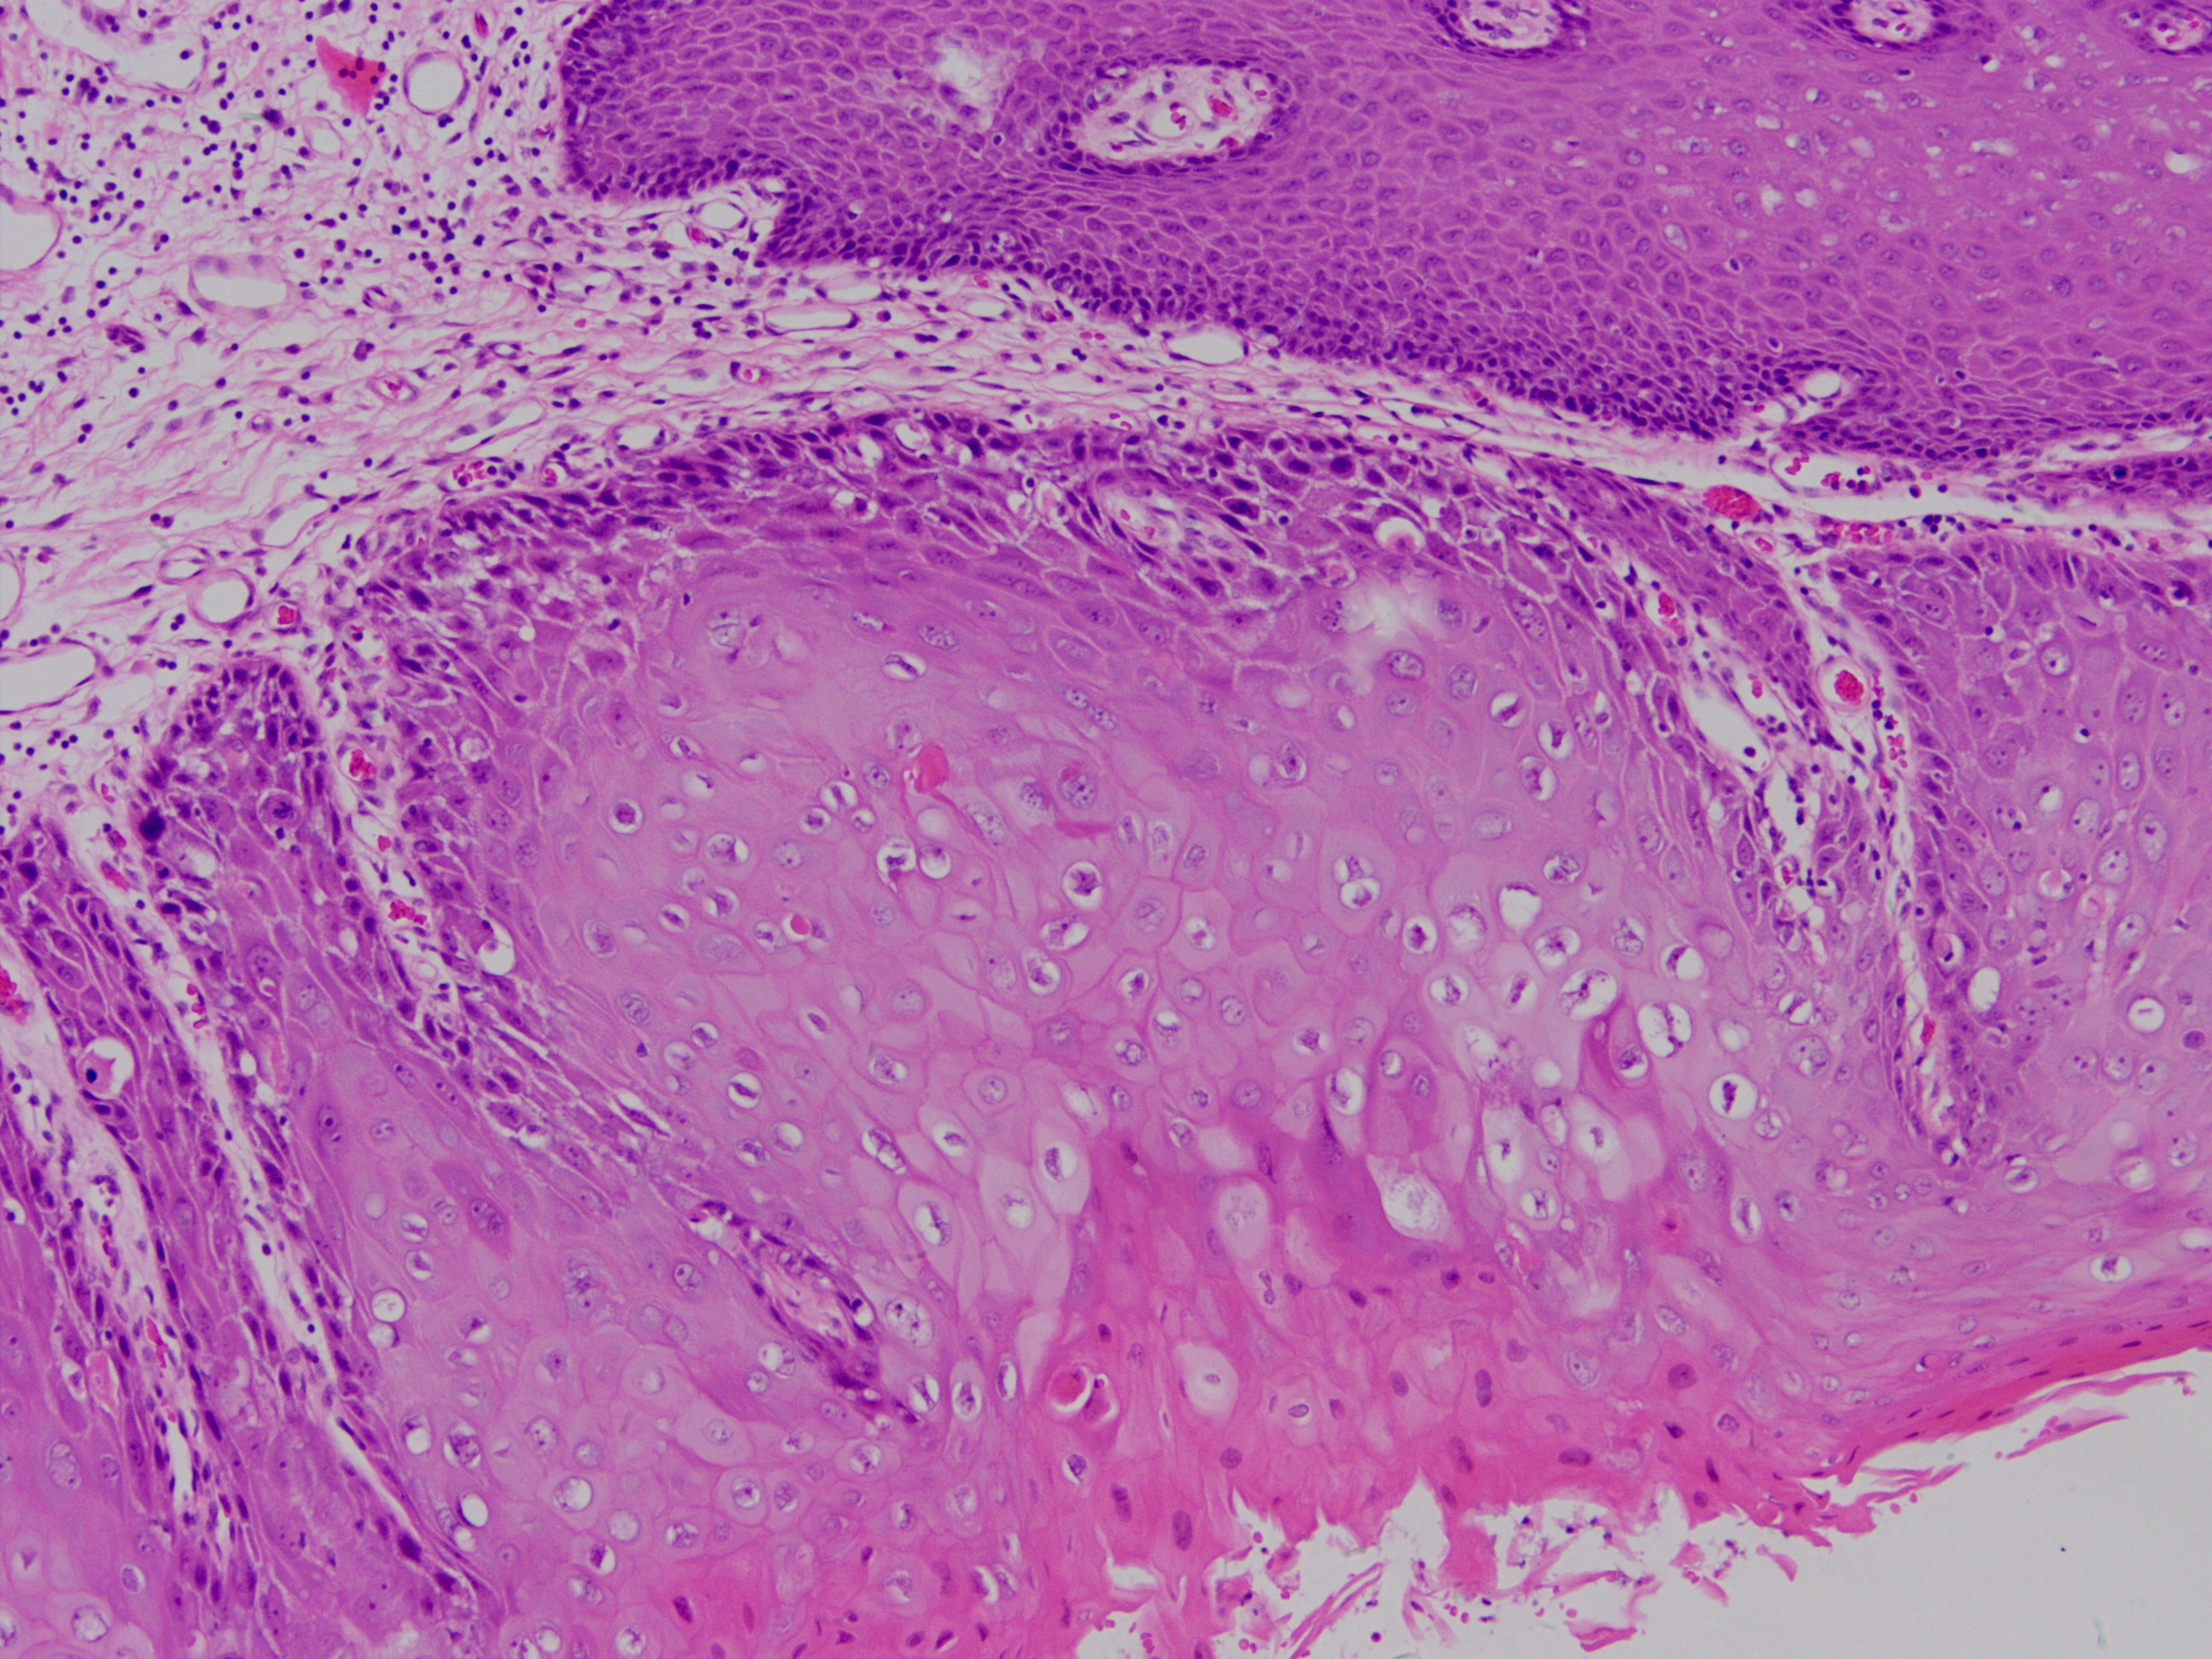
Above: original magnification ×100.
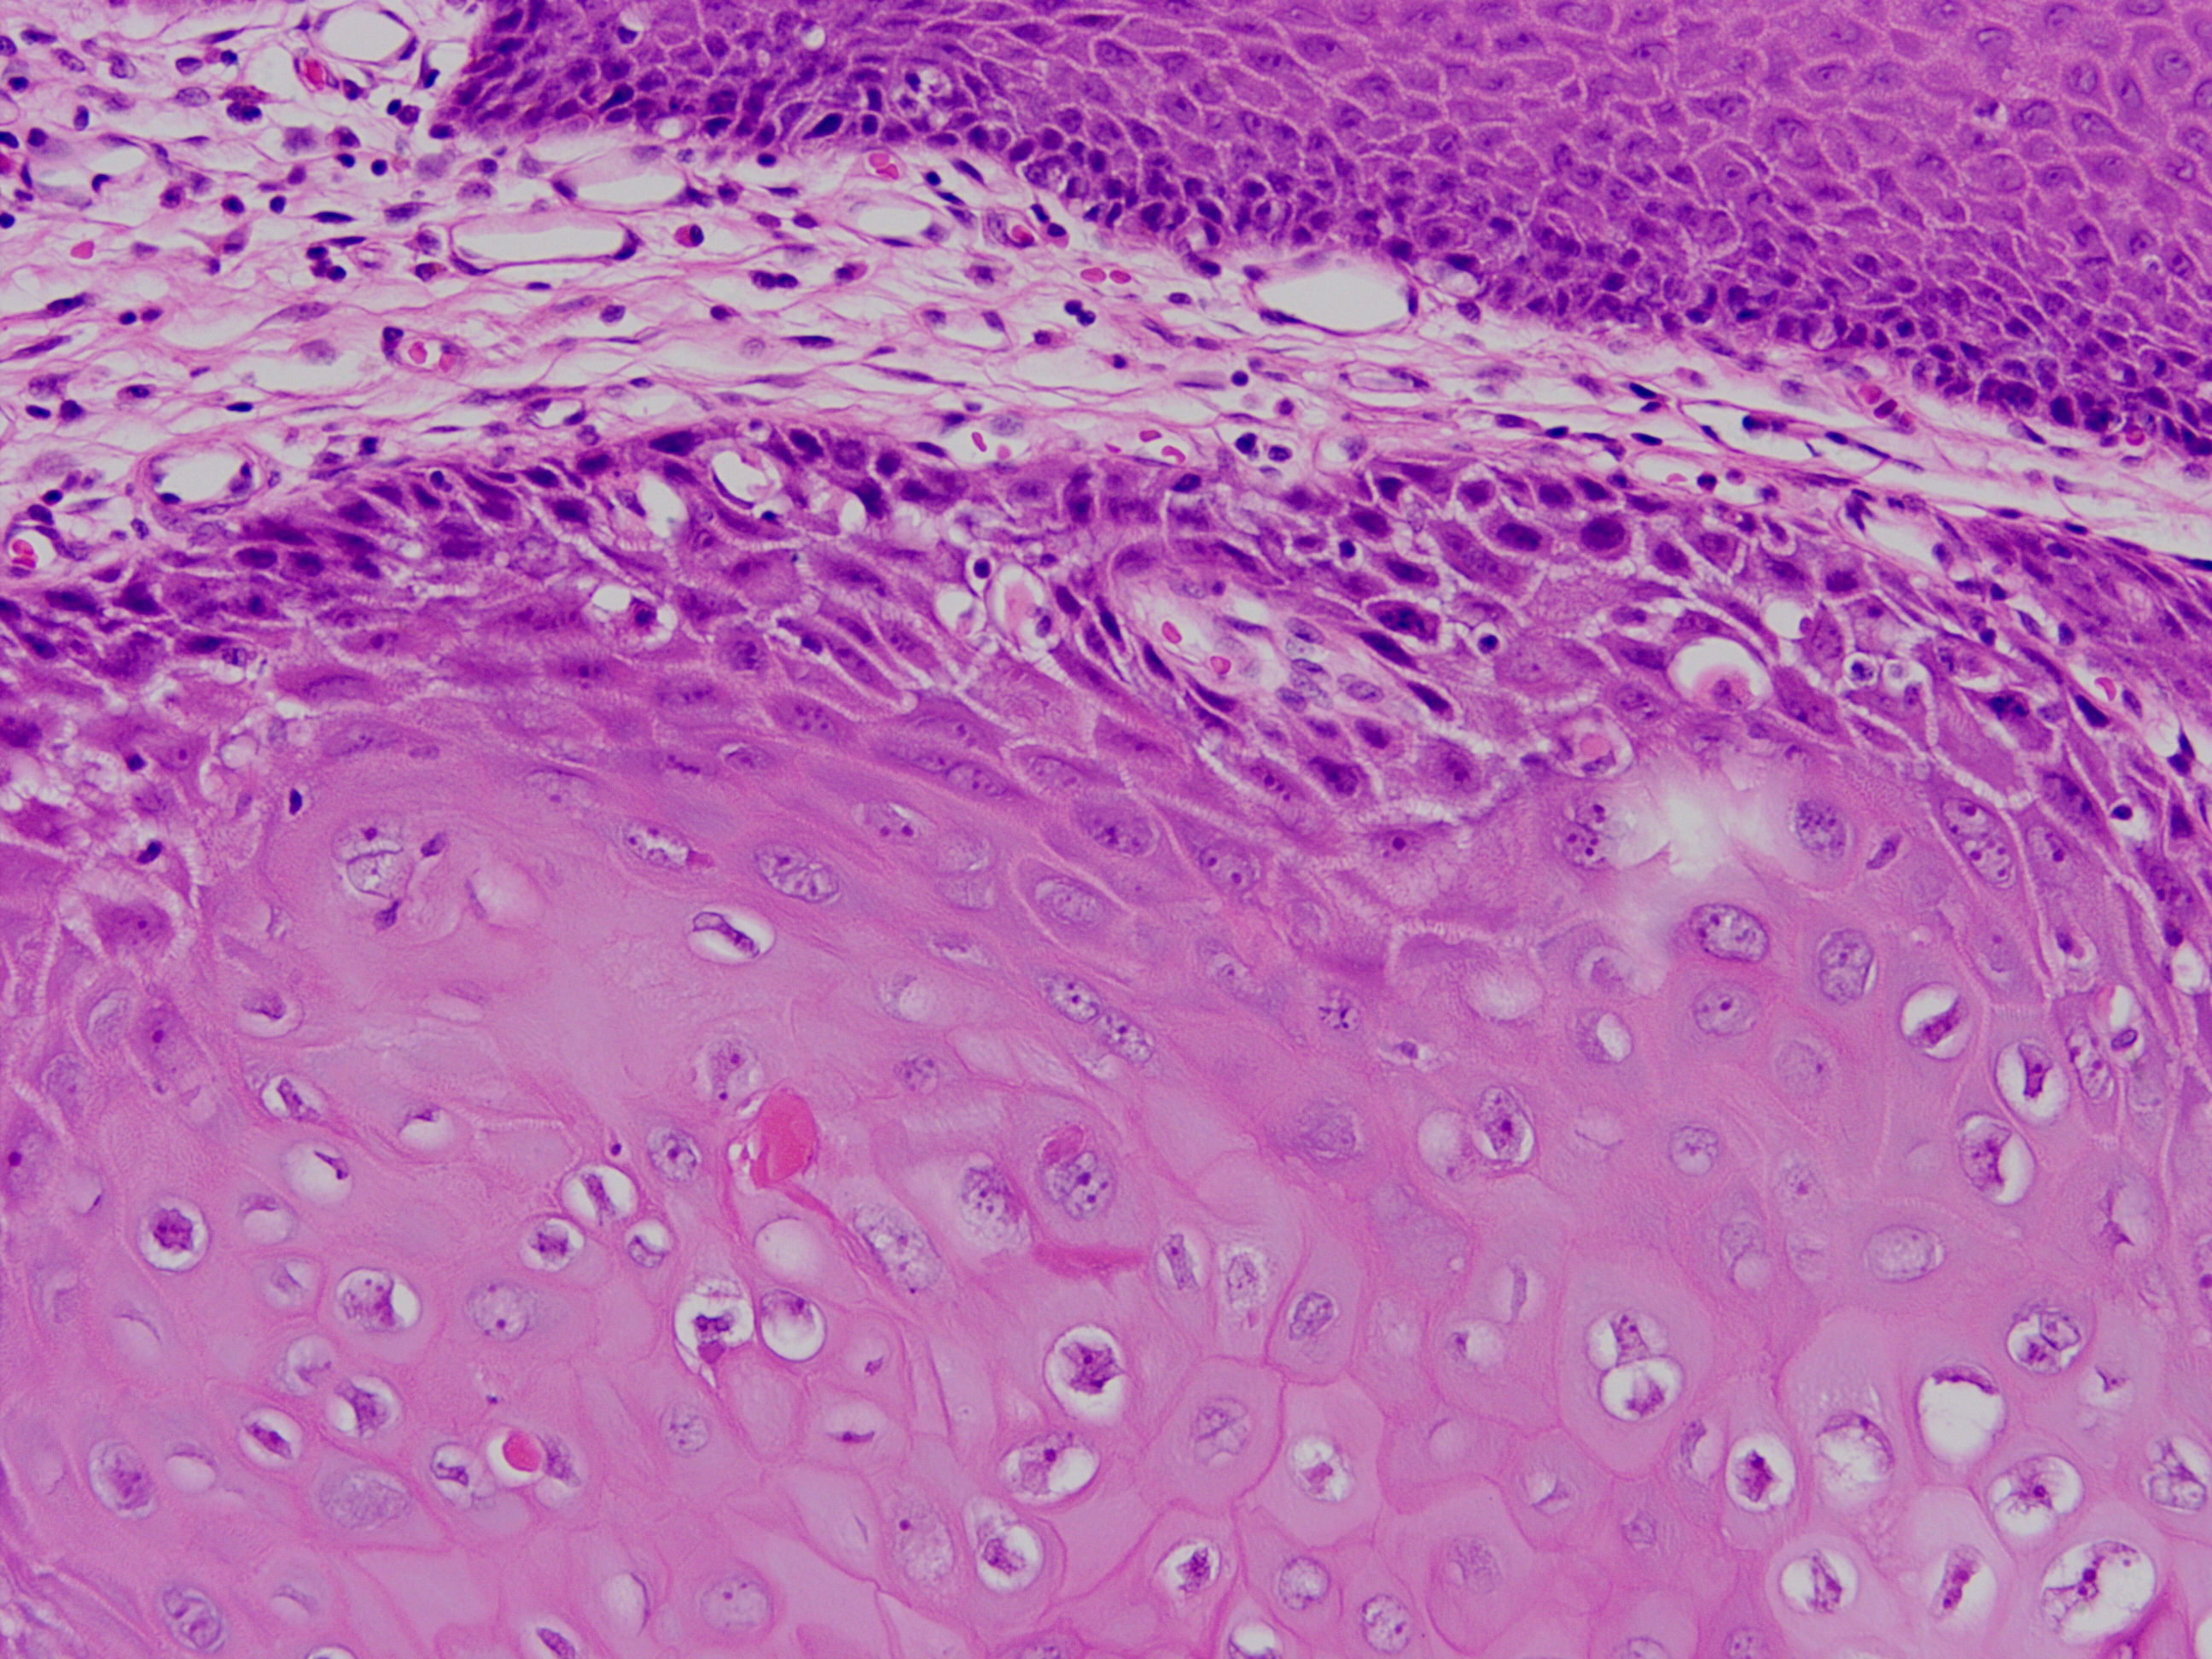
Above: original magnification ×200.
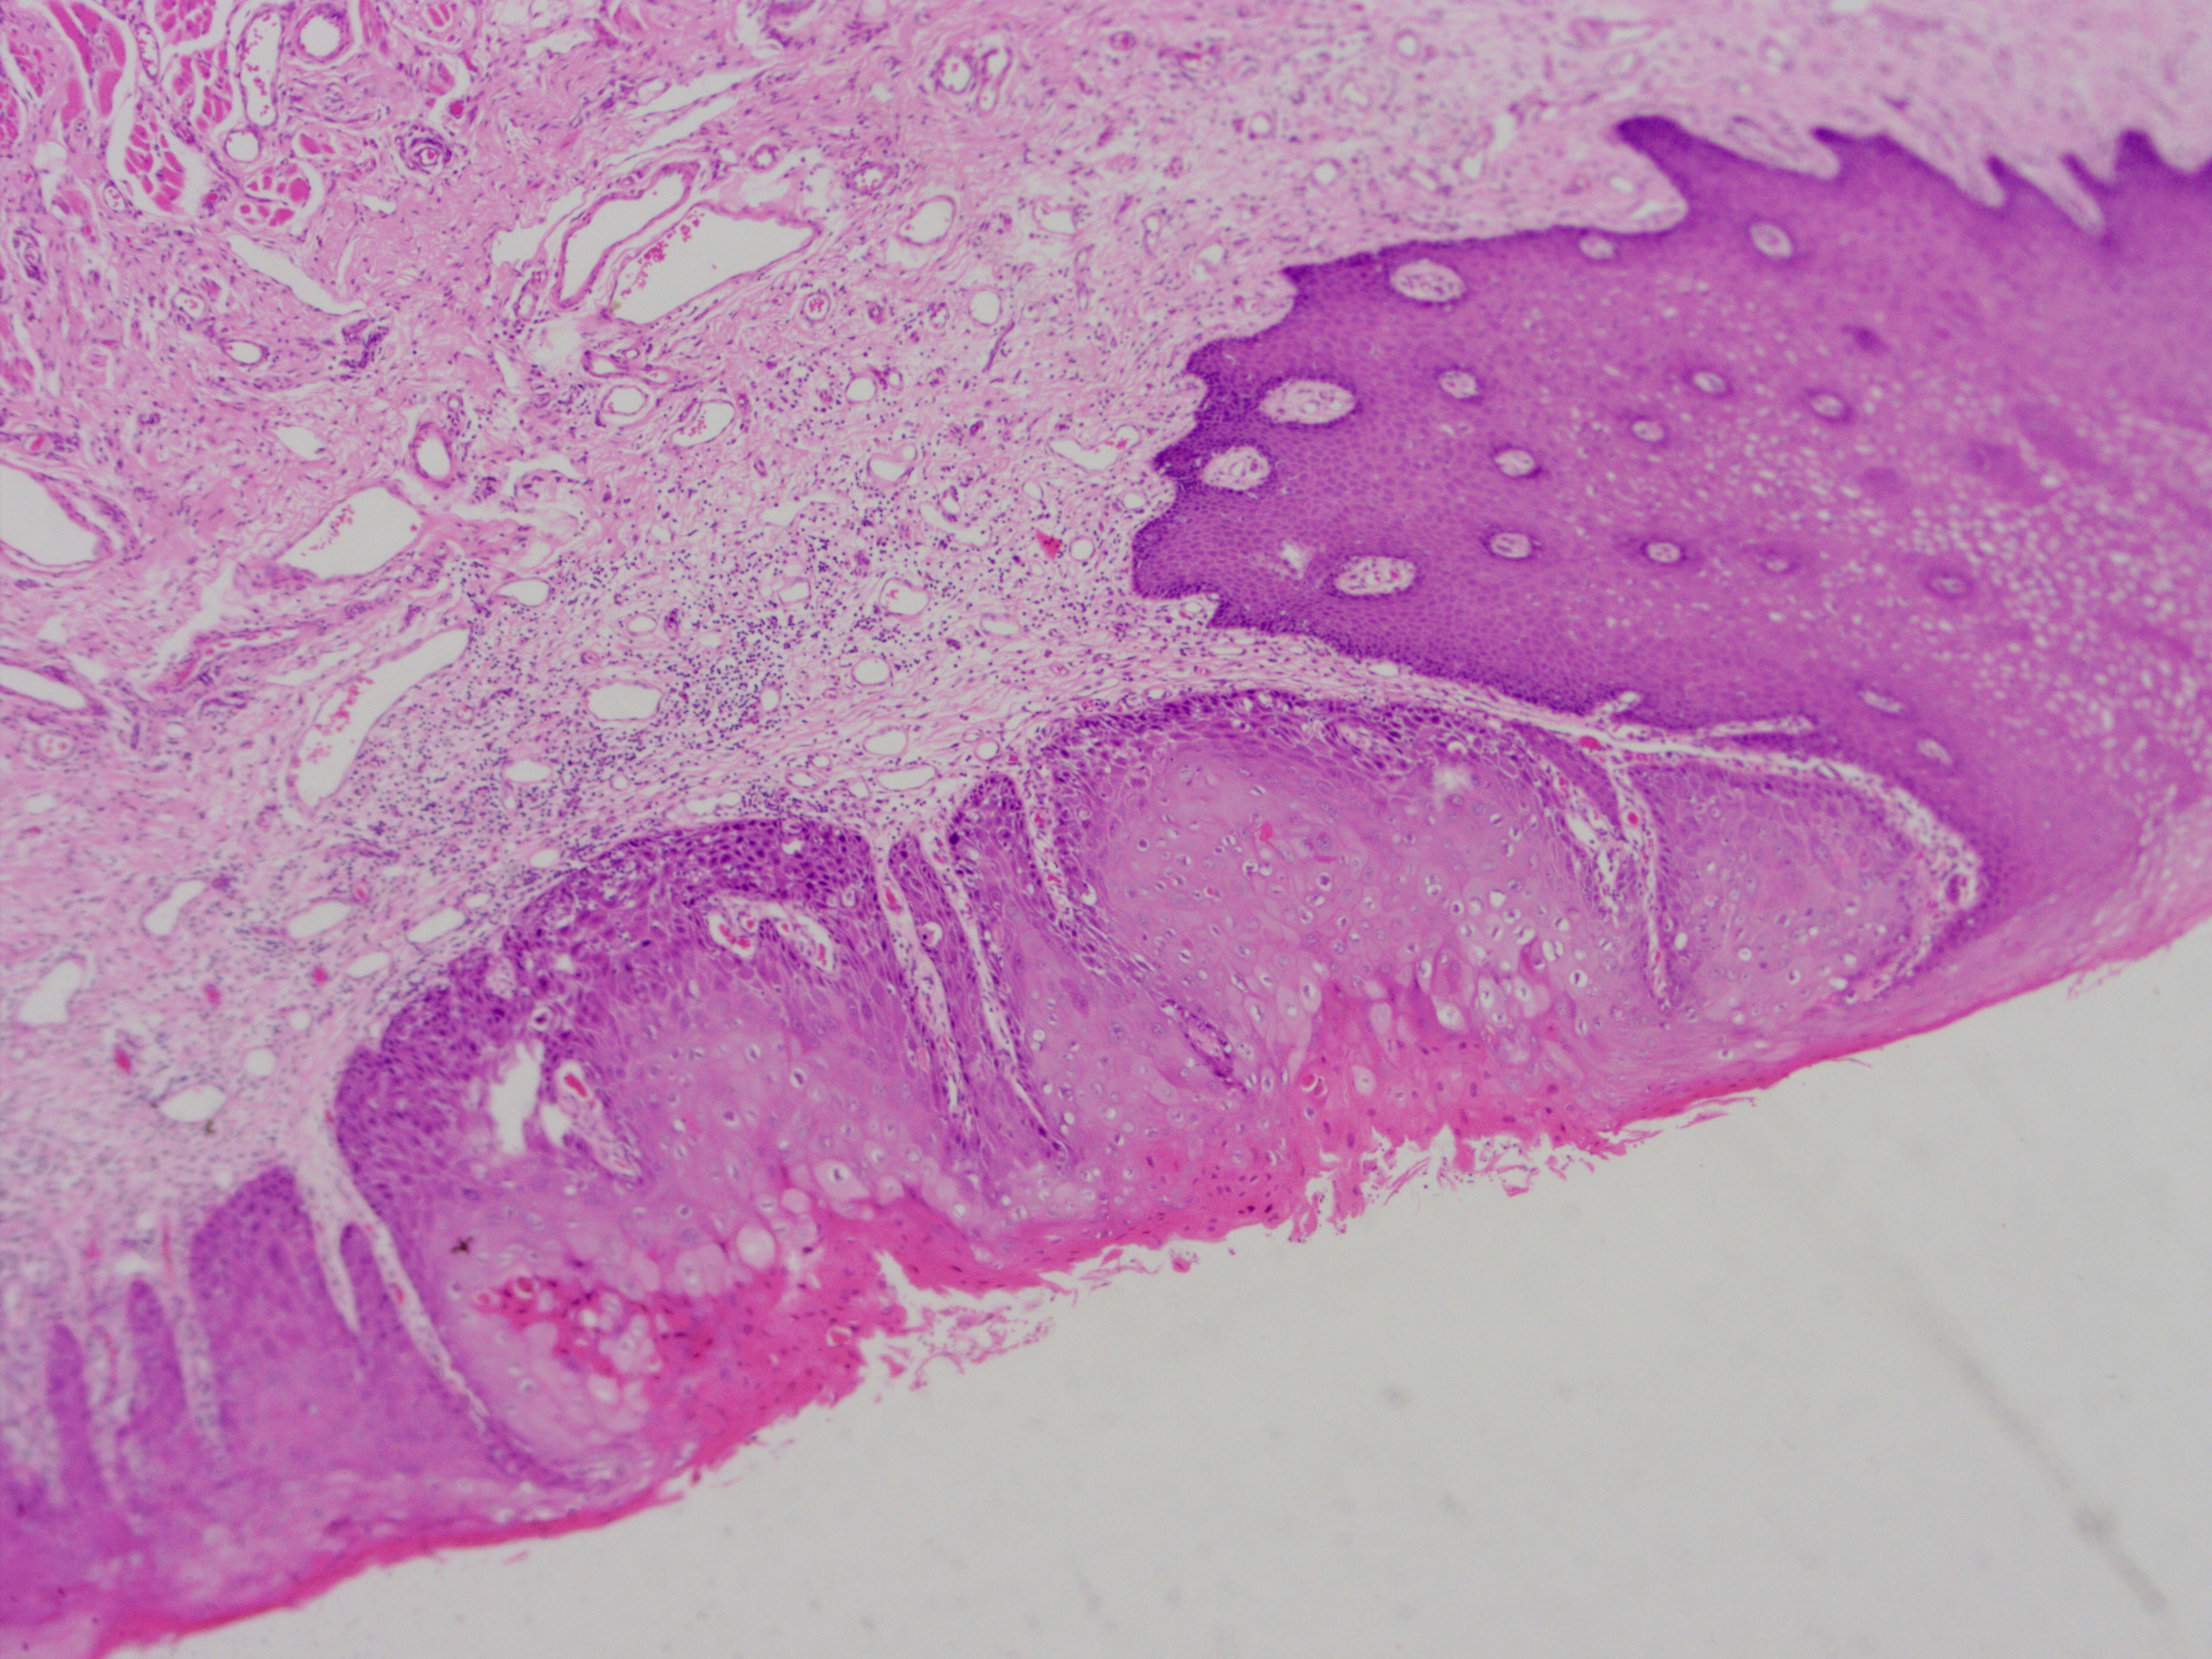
Above: original magnification ×40.
Hematoxylin and eosin section from the tongue, with the tumor photographed through the microscope.
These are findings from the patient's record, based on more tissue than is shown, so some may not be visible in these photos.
Diagnosis: oral squamous cell carcinoma
Differentiation: well differentiated
Perineural invasion (PNI): not recorded
Intravascular tumor emboli: not recorded
Metastasis to head and neck lymph nodes: not recorded
Resection margin: negative